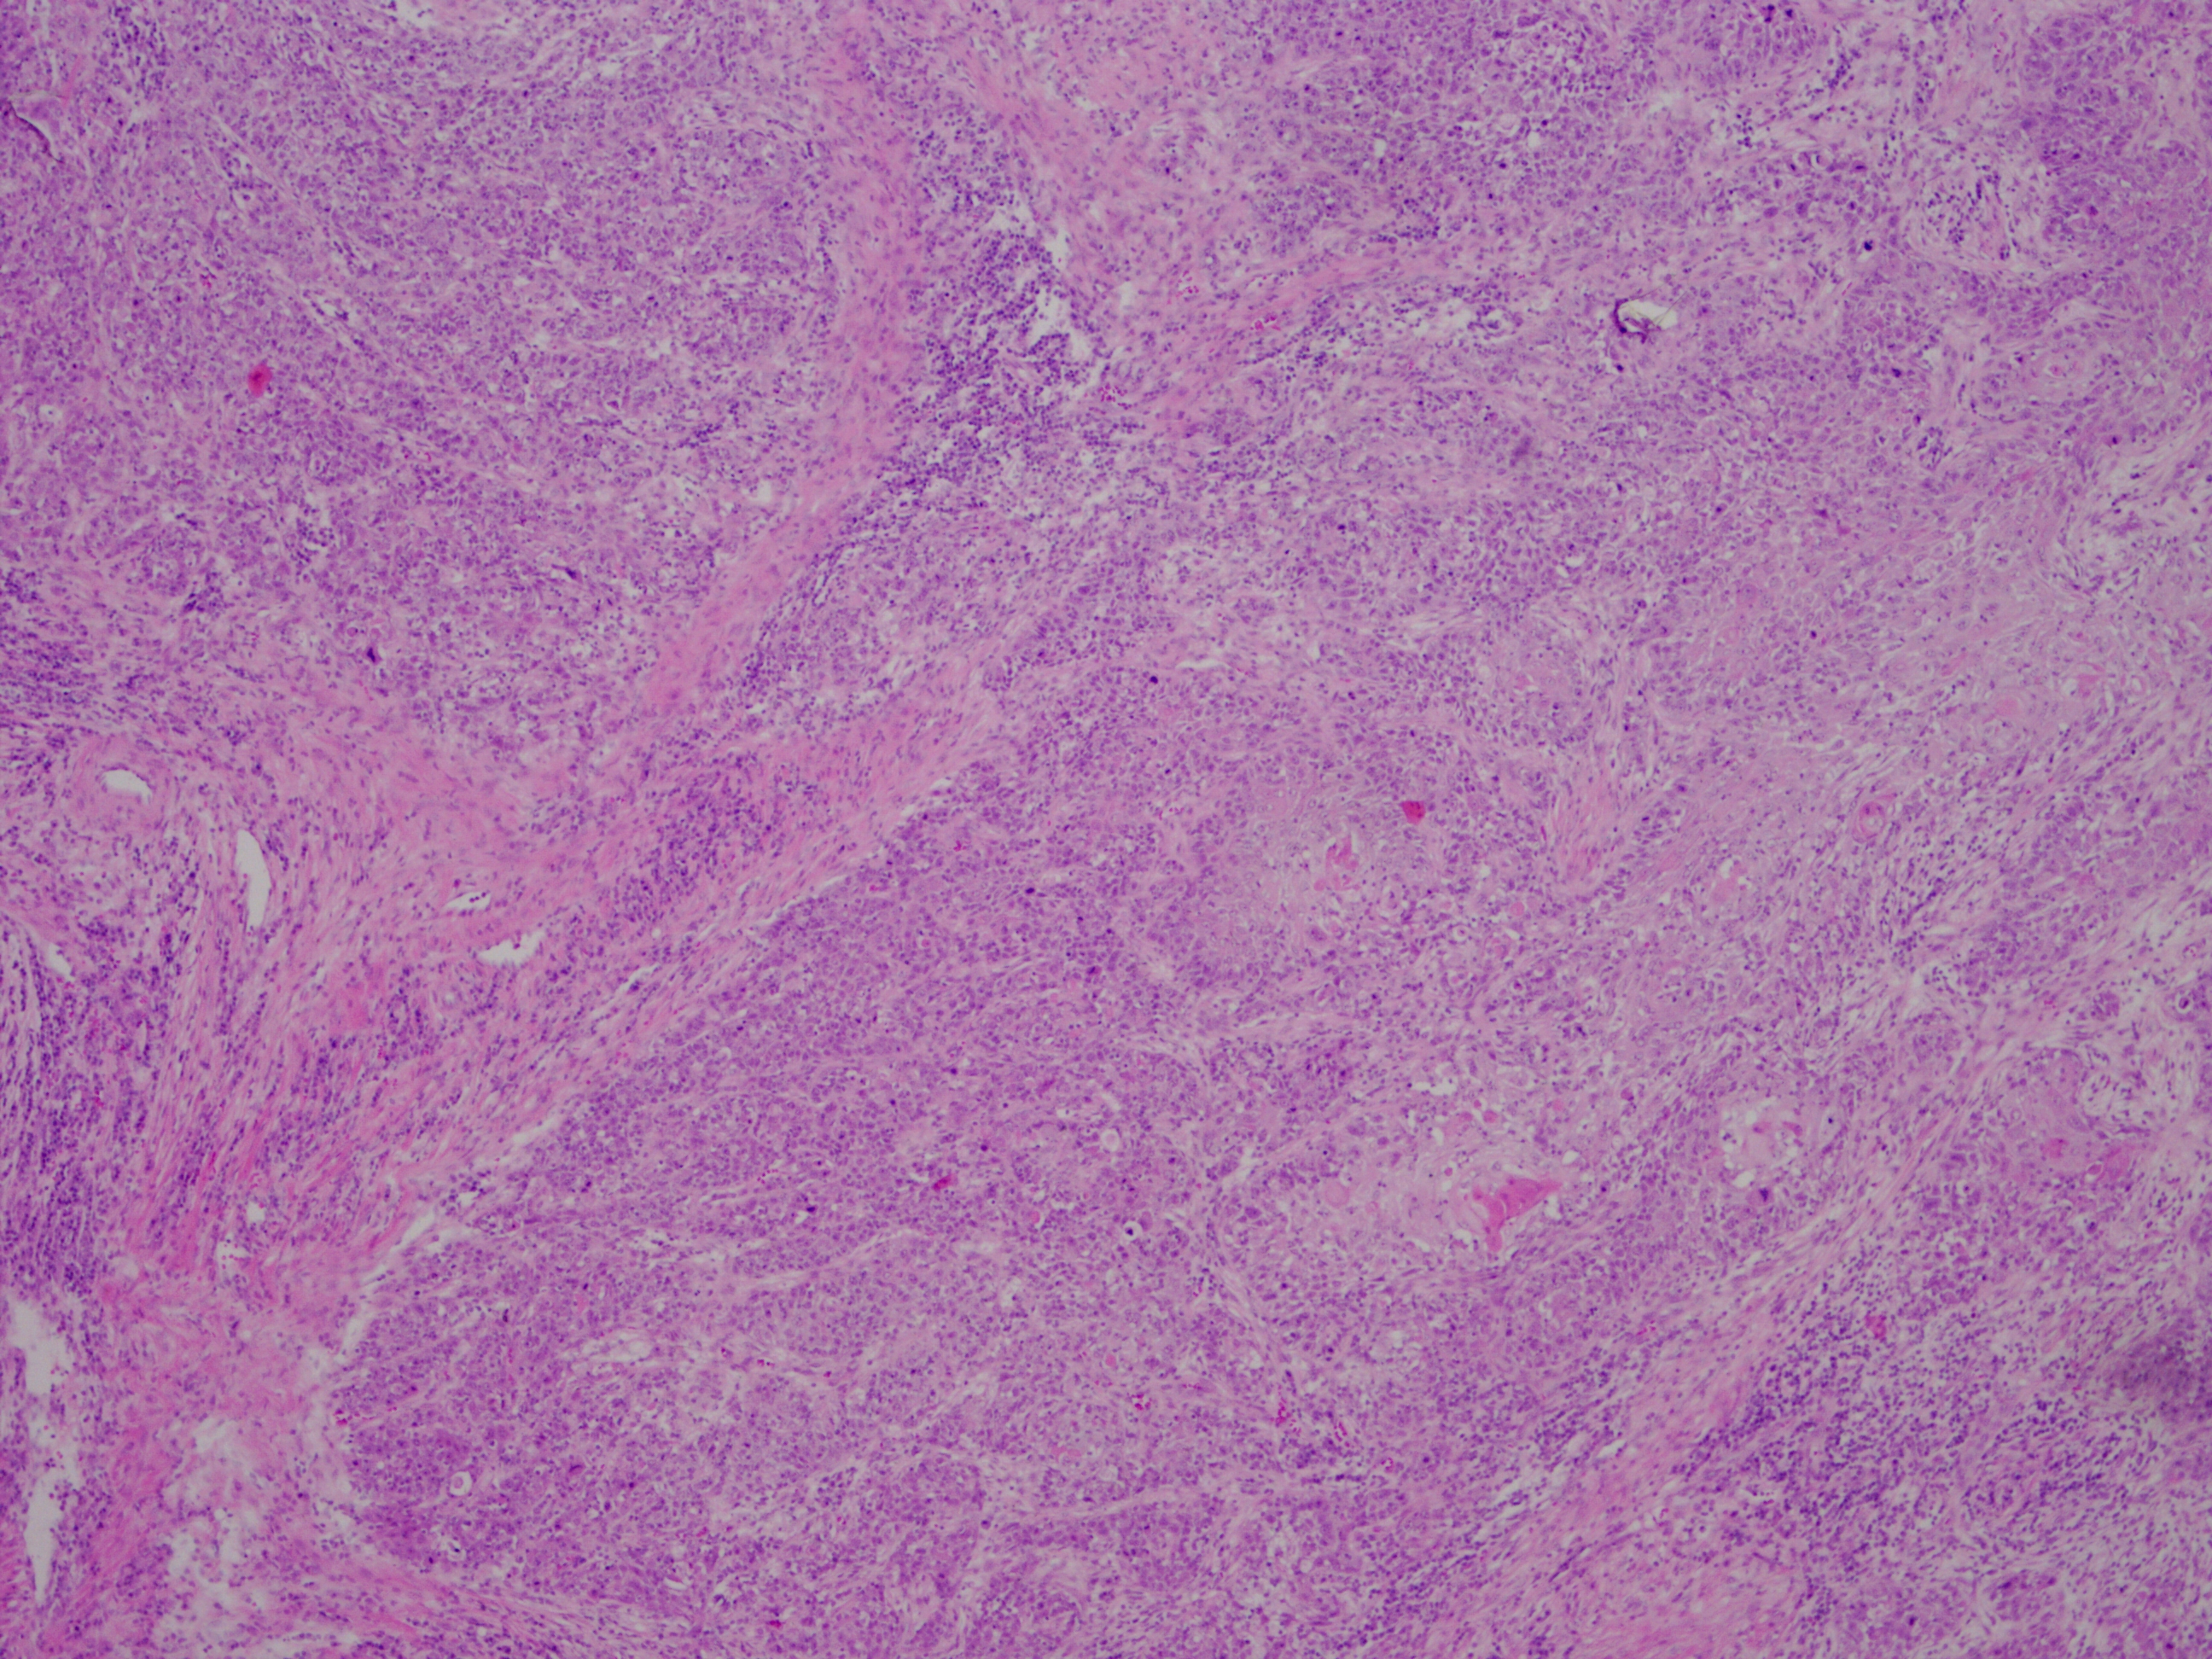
Above: ×40.
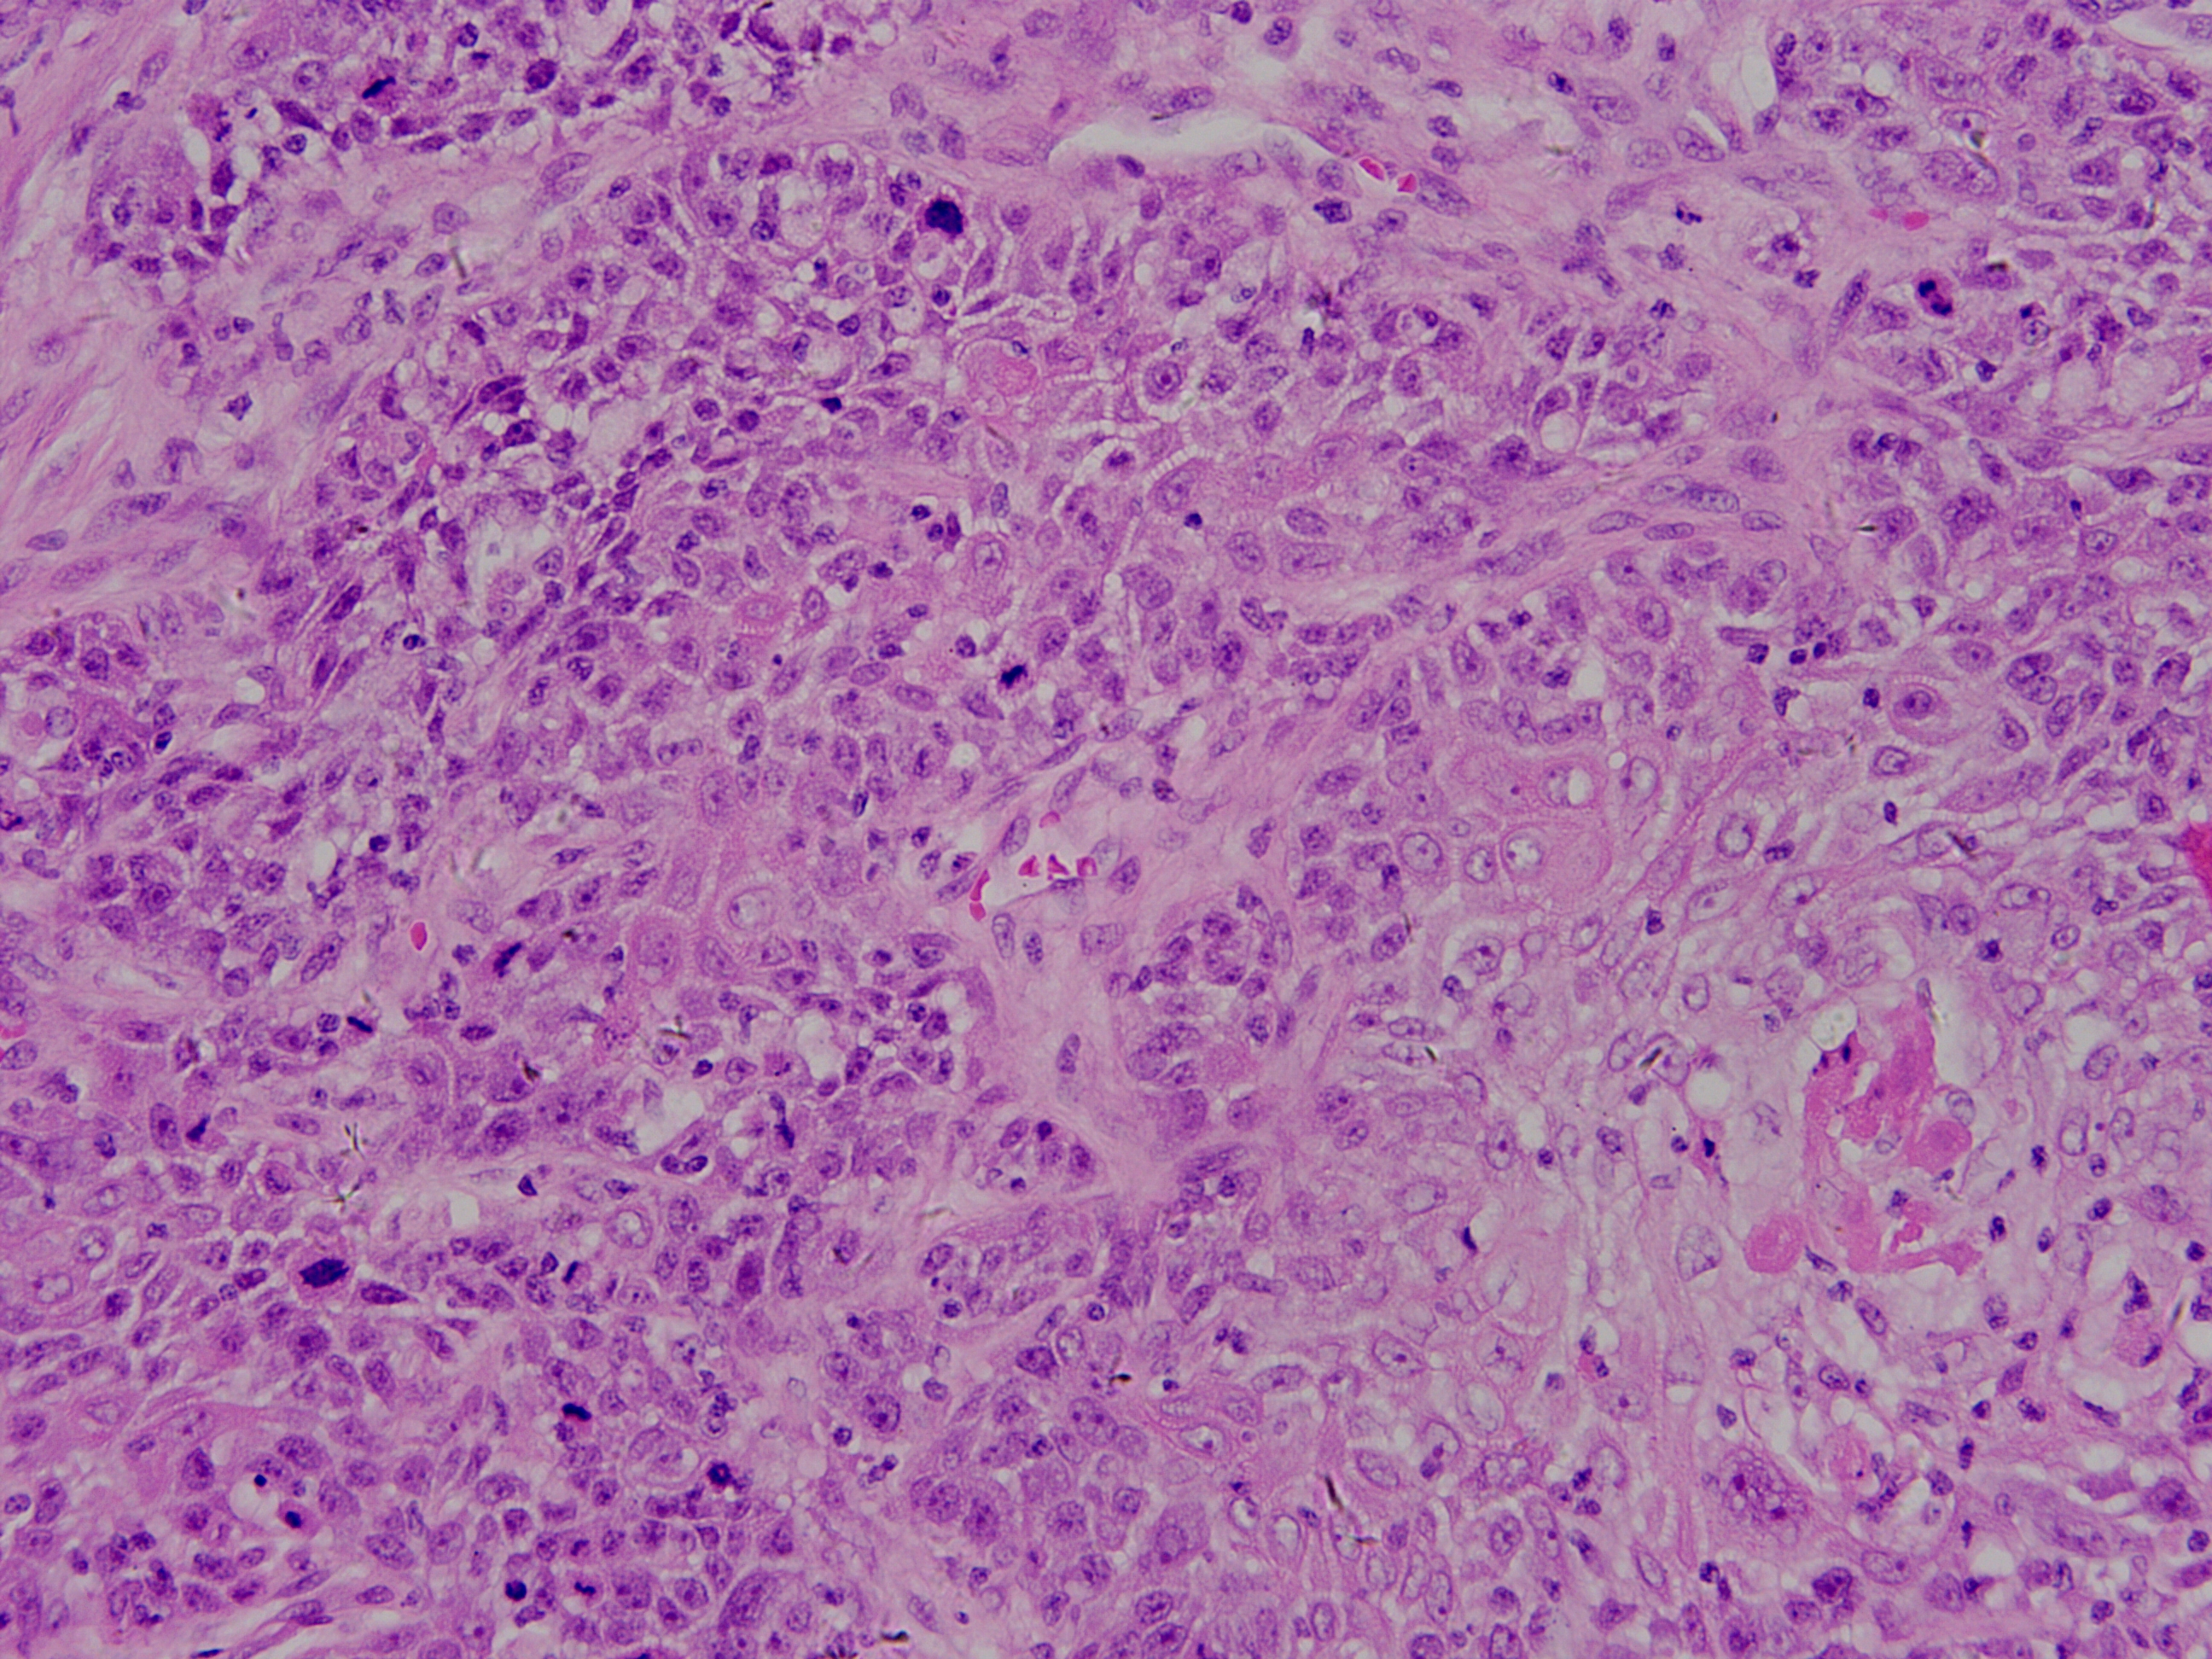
Above: ×200.
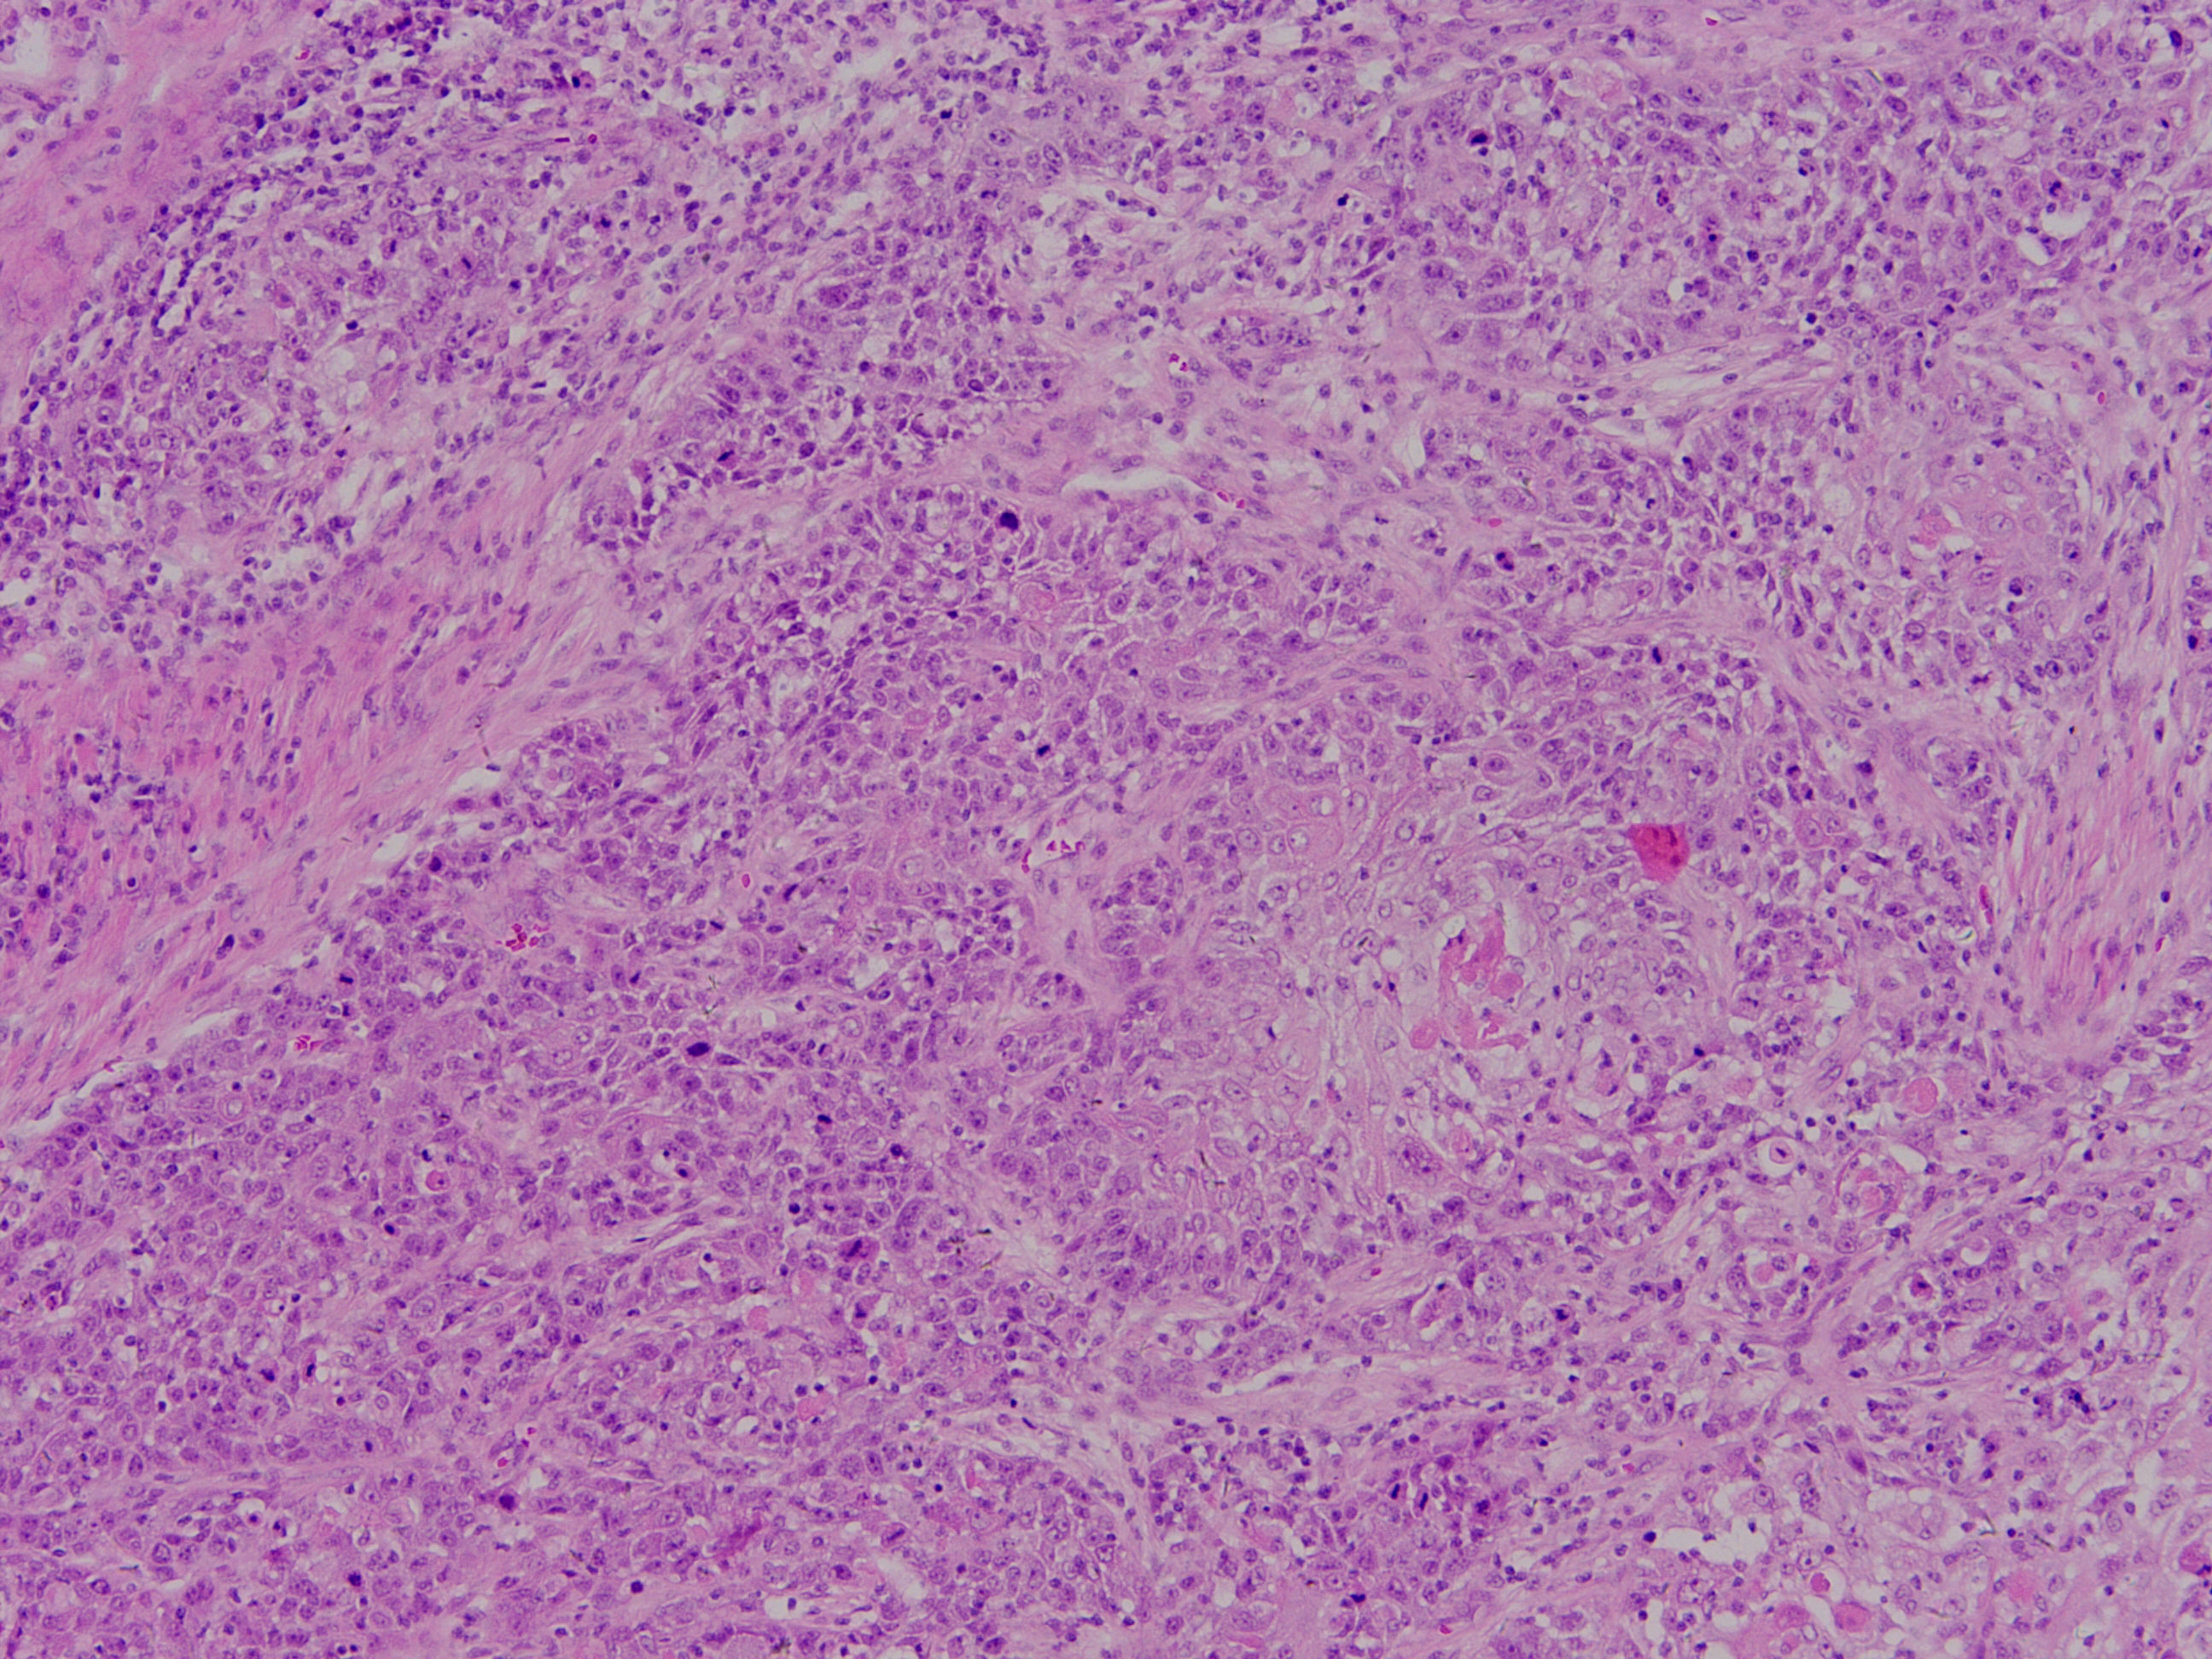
Above: ×100.
Histology of a lesion of the gingiva or jaw (H&E). The pathologist photographed the tumor core.
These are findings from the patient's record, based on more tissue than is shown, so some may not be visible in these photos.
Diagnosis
Moderately differentiated oral squamous cell carcinoma.
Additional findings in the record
No evidence of perineural invasion, intravascular tumor emboli or regional lymph node metastasis is recorded. The surgical margin was negative.